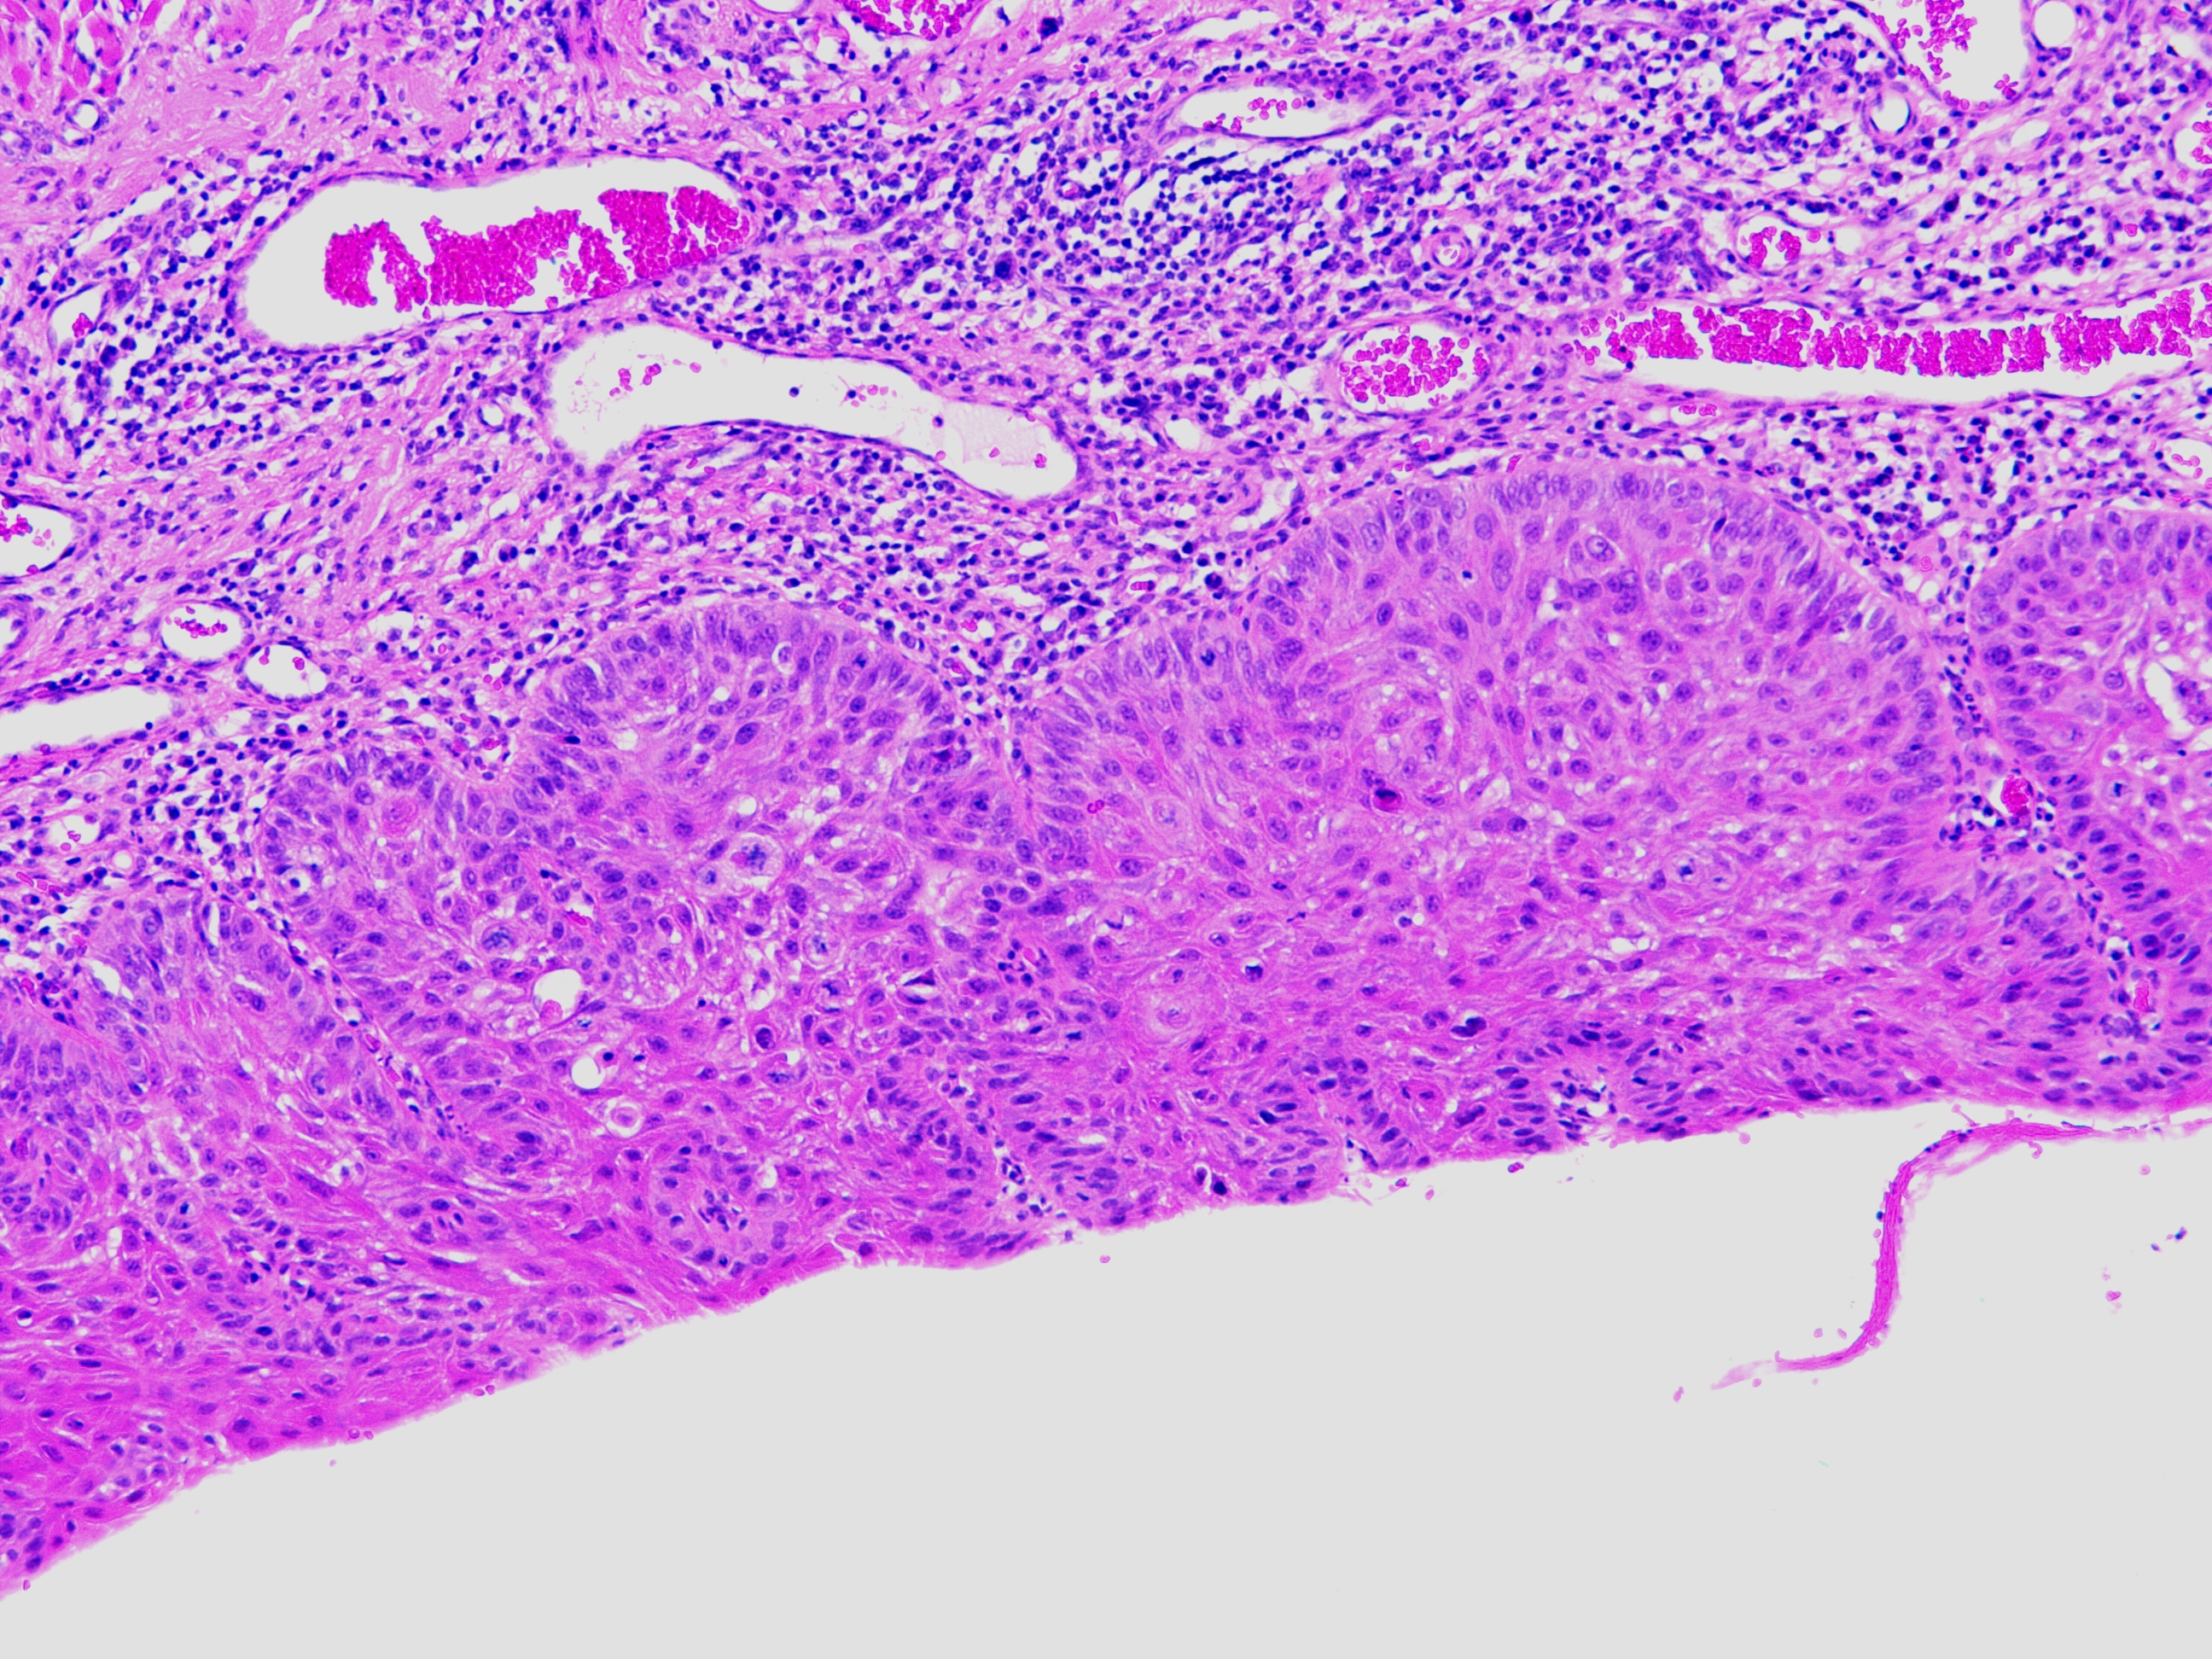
(H&E, 10× objective)
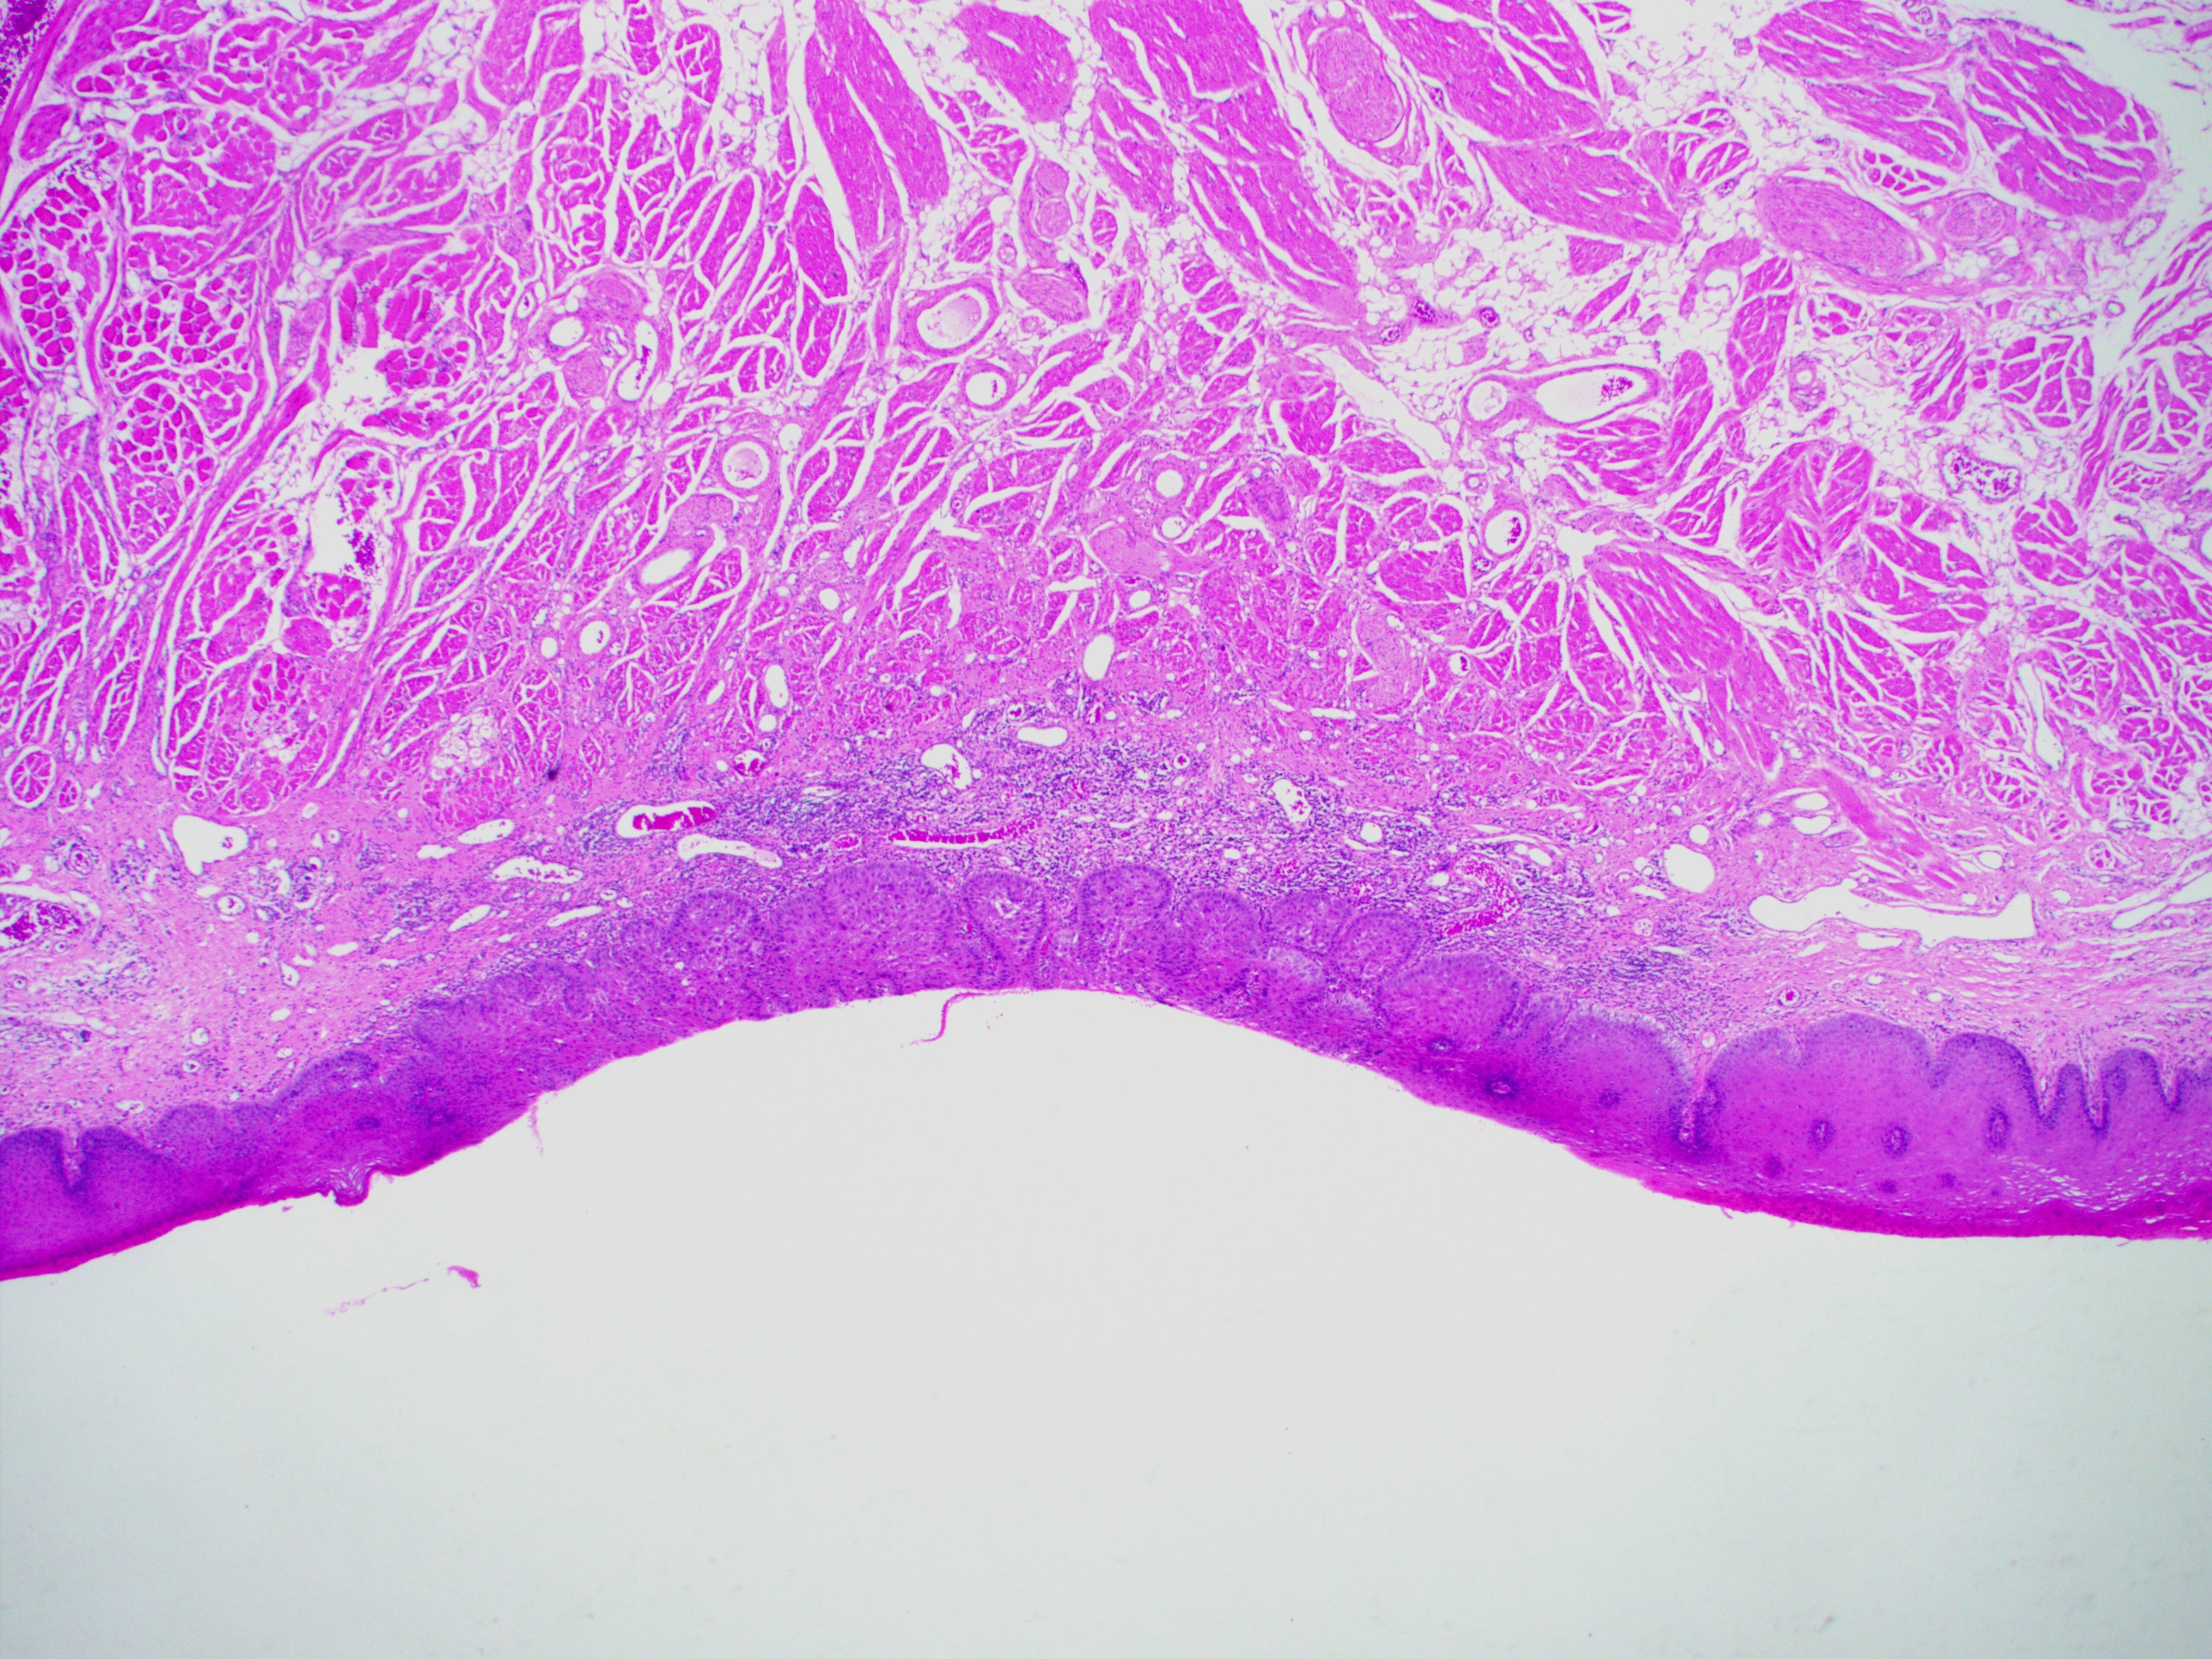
(H&E, 2× objective)
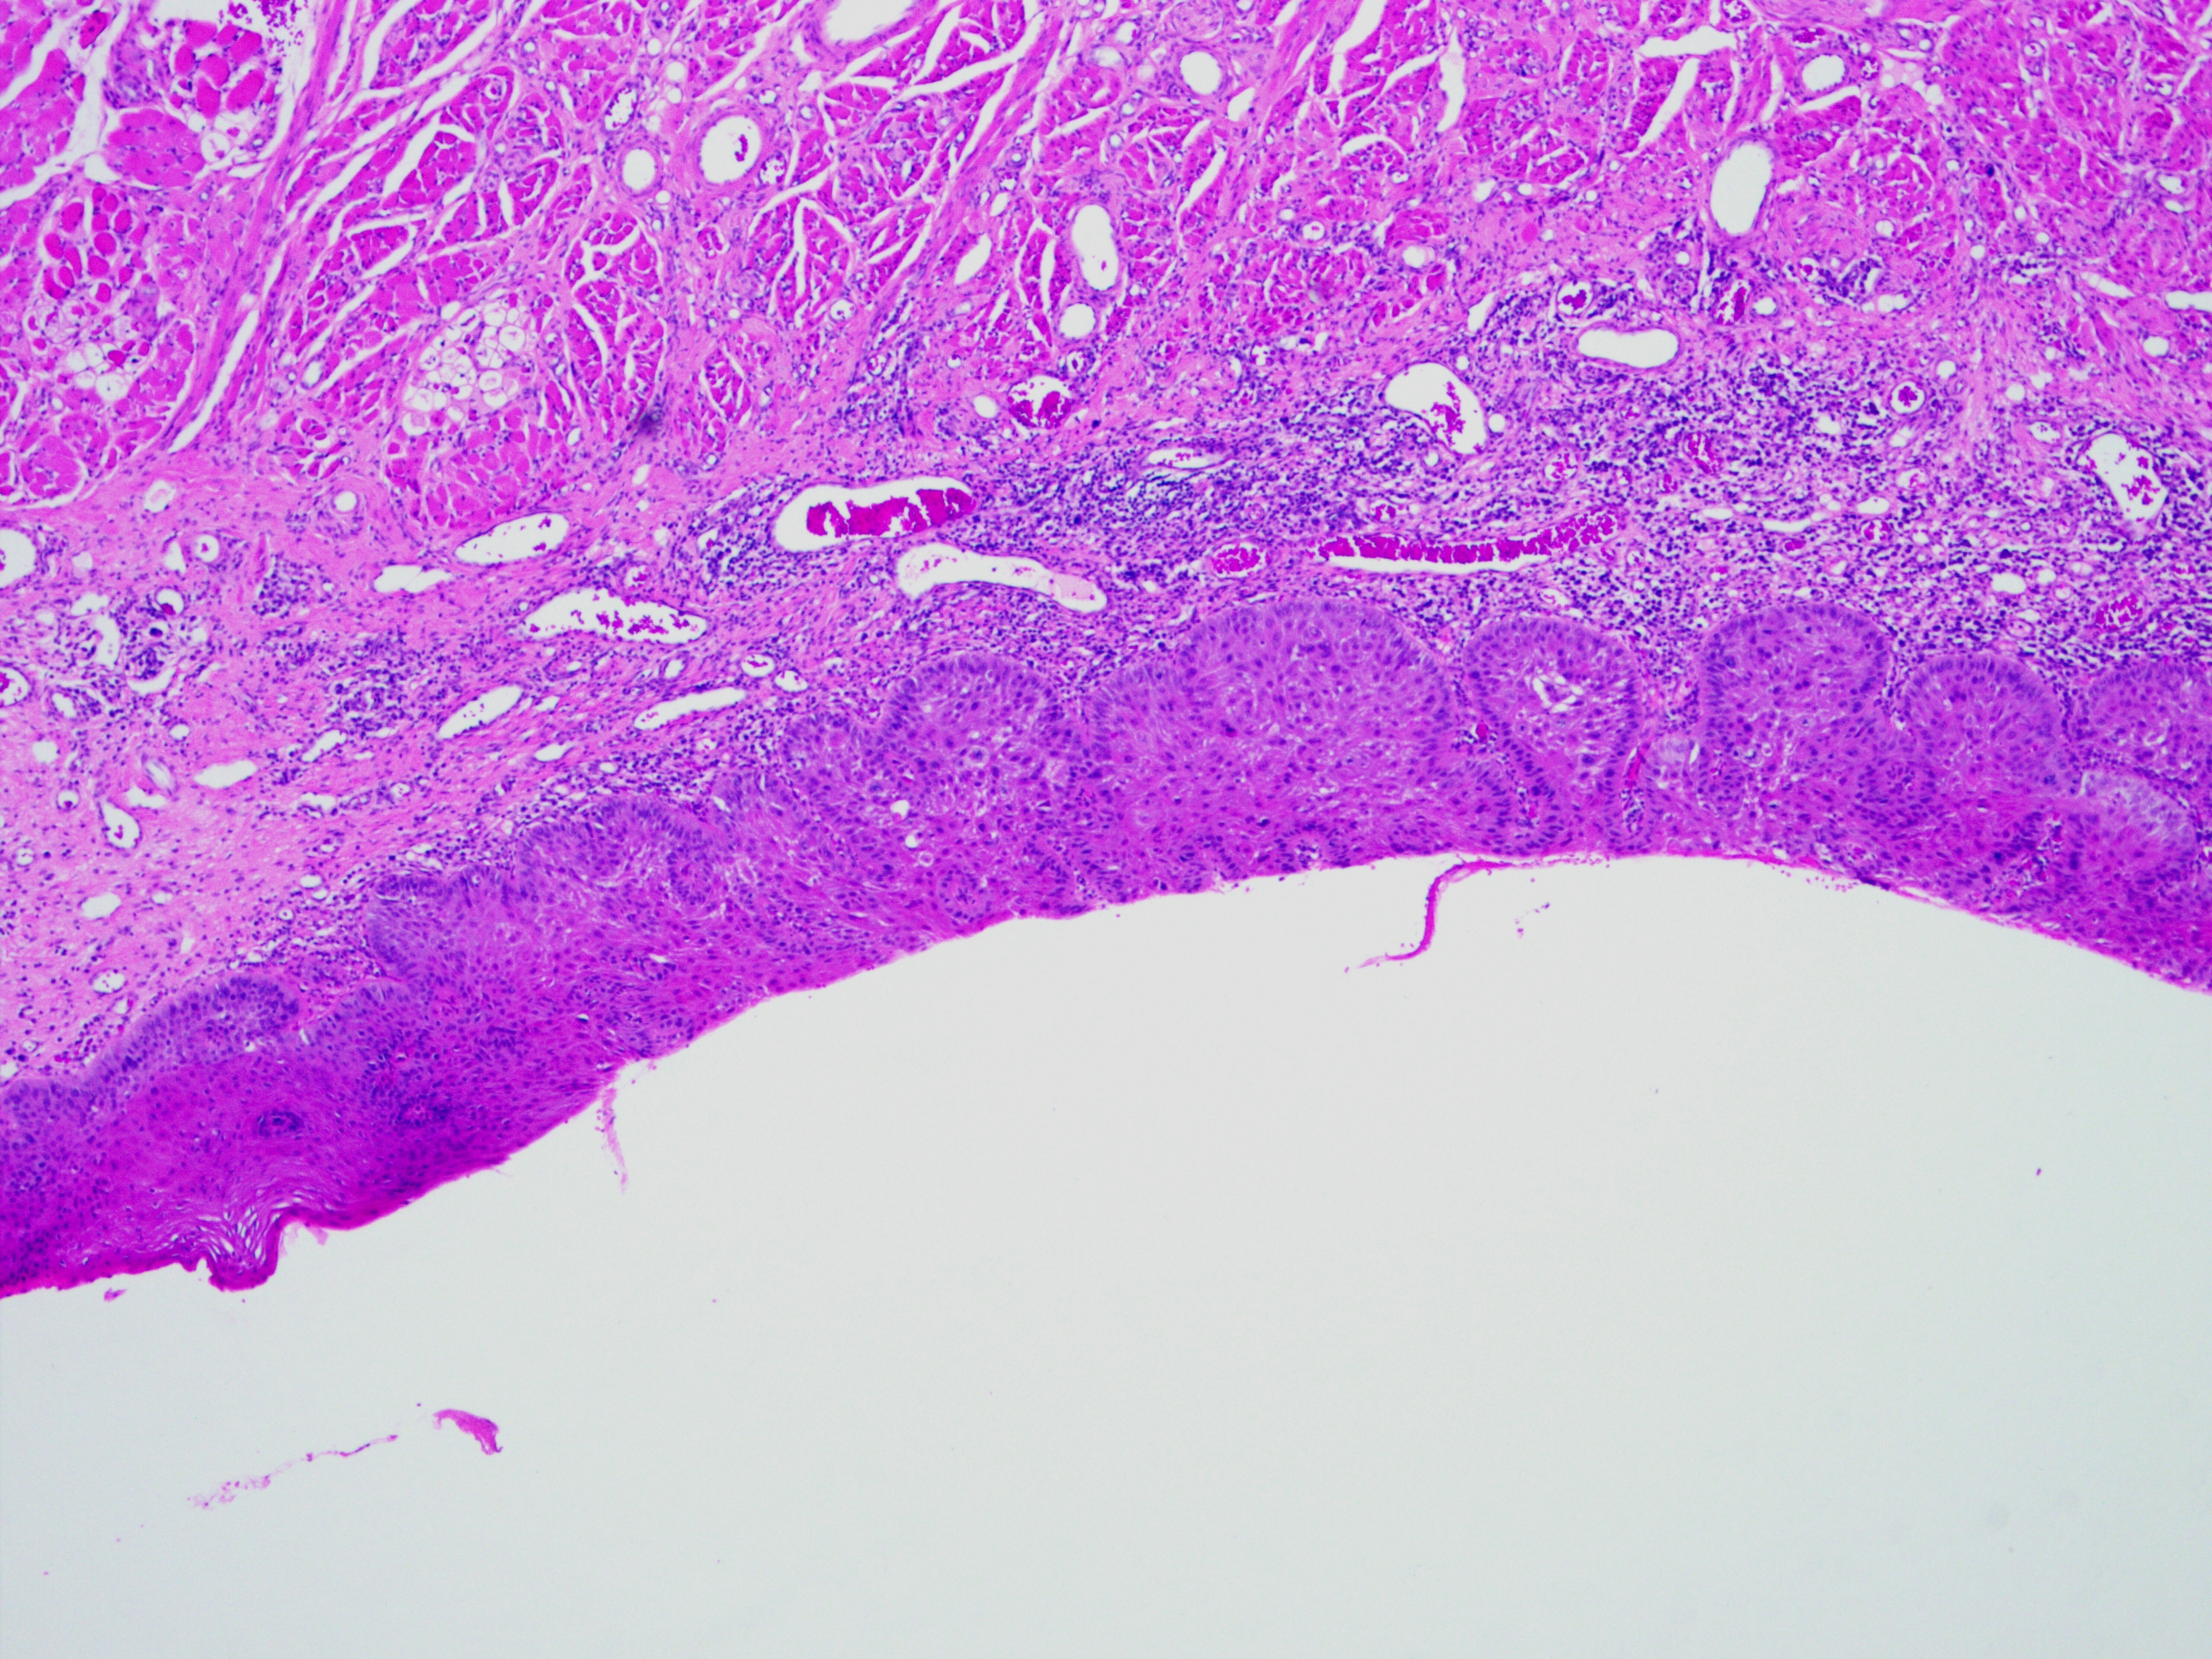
(H&E, 4× objective)
Formalin-fixed, paraffin-embedded tissue from the tongue, stained with H&E; three views of one area from the lesion.
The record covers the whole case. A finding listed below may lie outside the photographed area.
The diagnosis is well differentiated squamous cell carcinoma (G1). No evidence of perineural invasion (PNI), intravascular tumor emboli or regional lymph node metastasis is recorded. The surgical margin was recorded as clear of tumor.